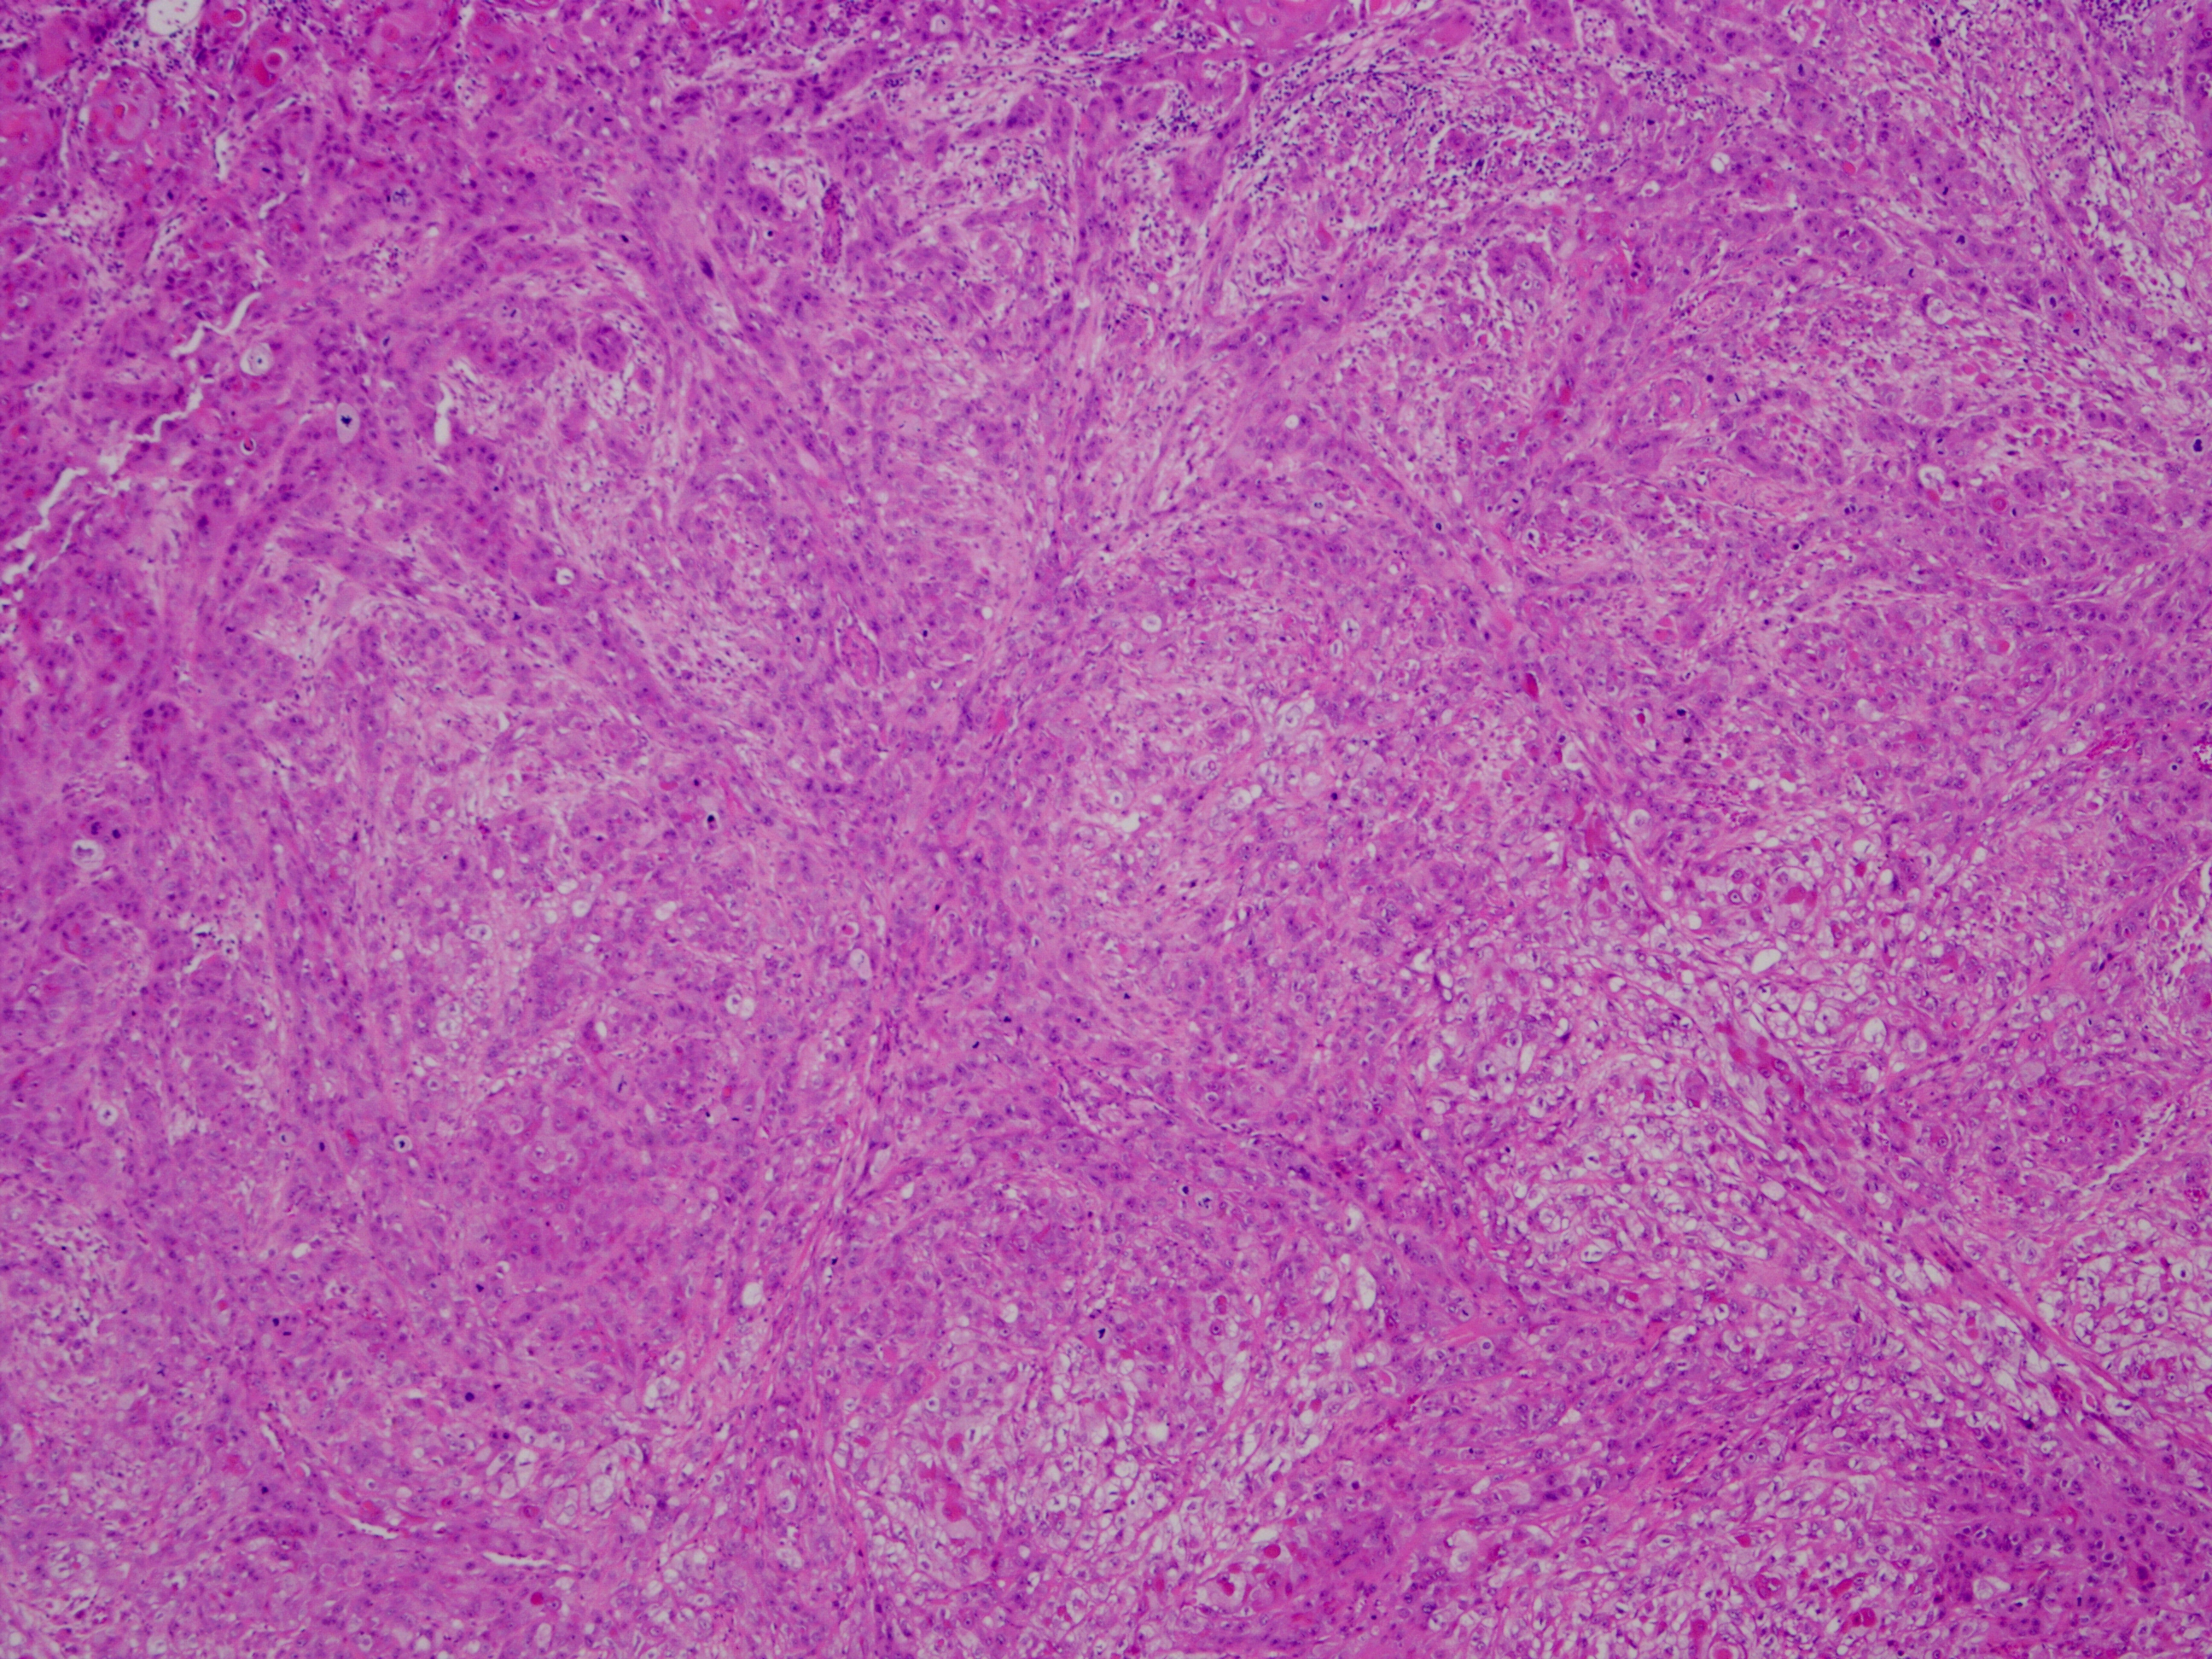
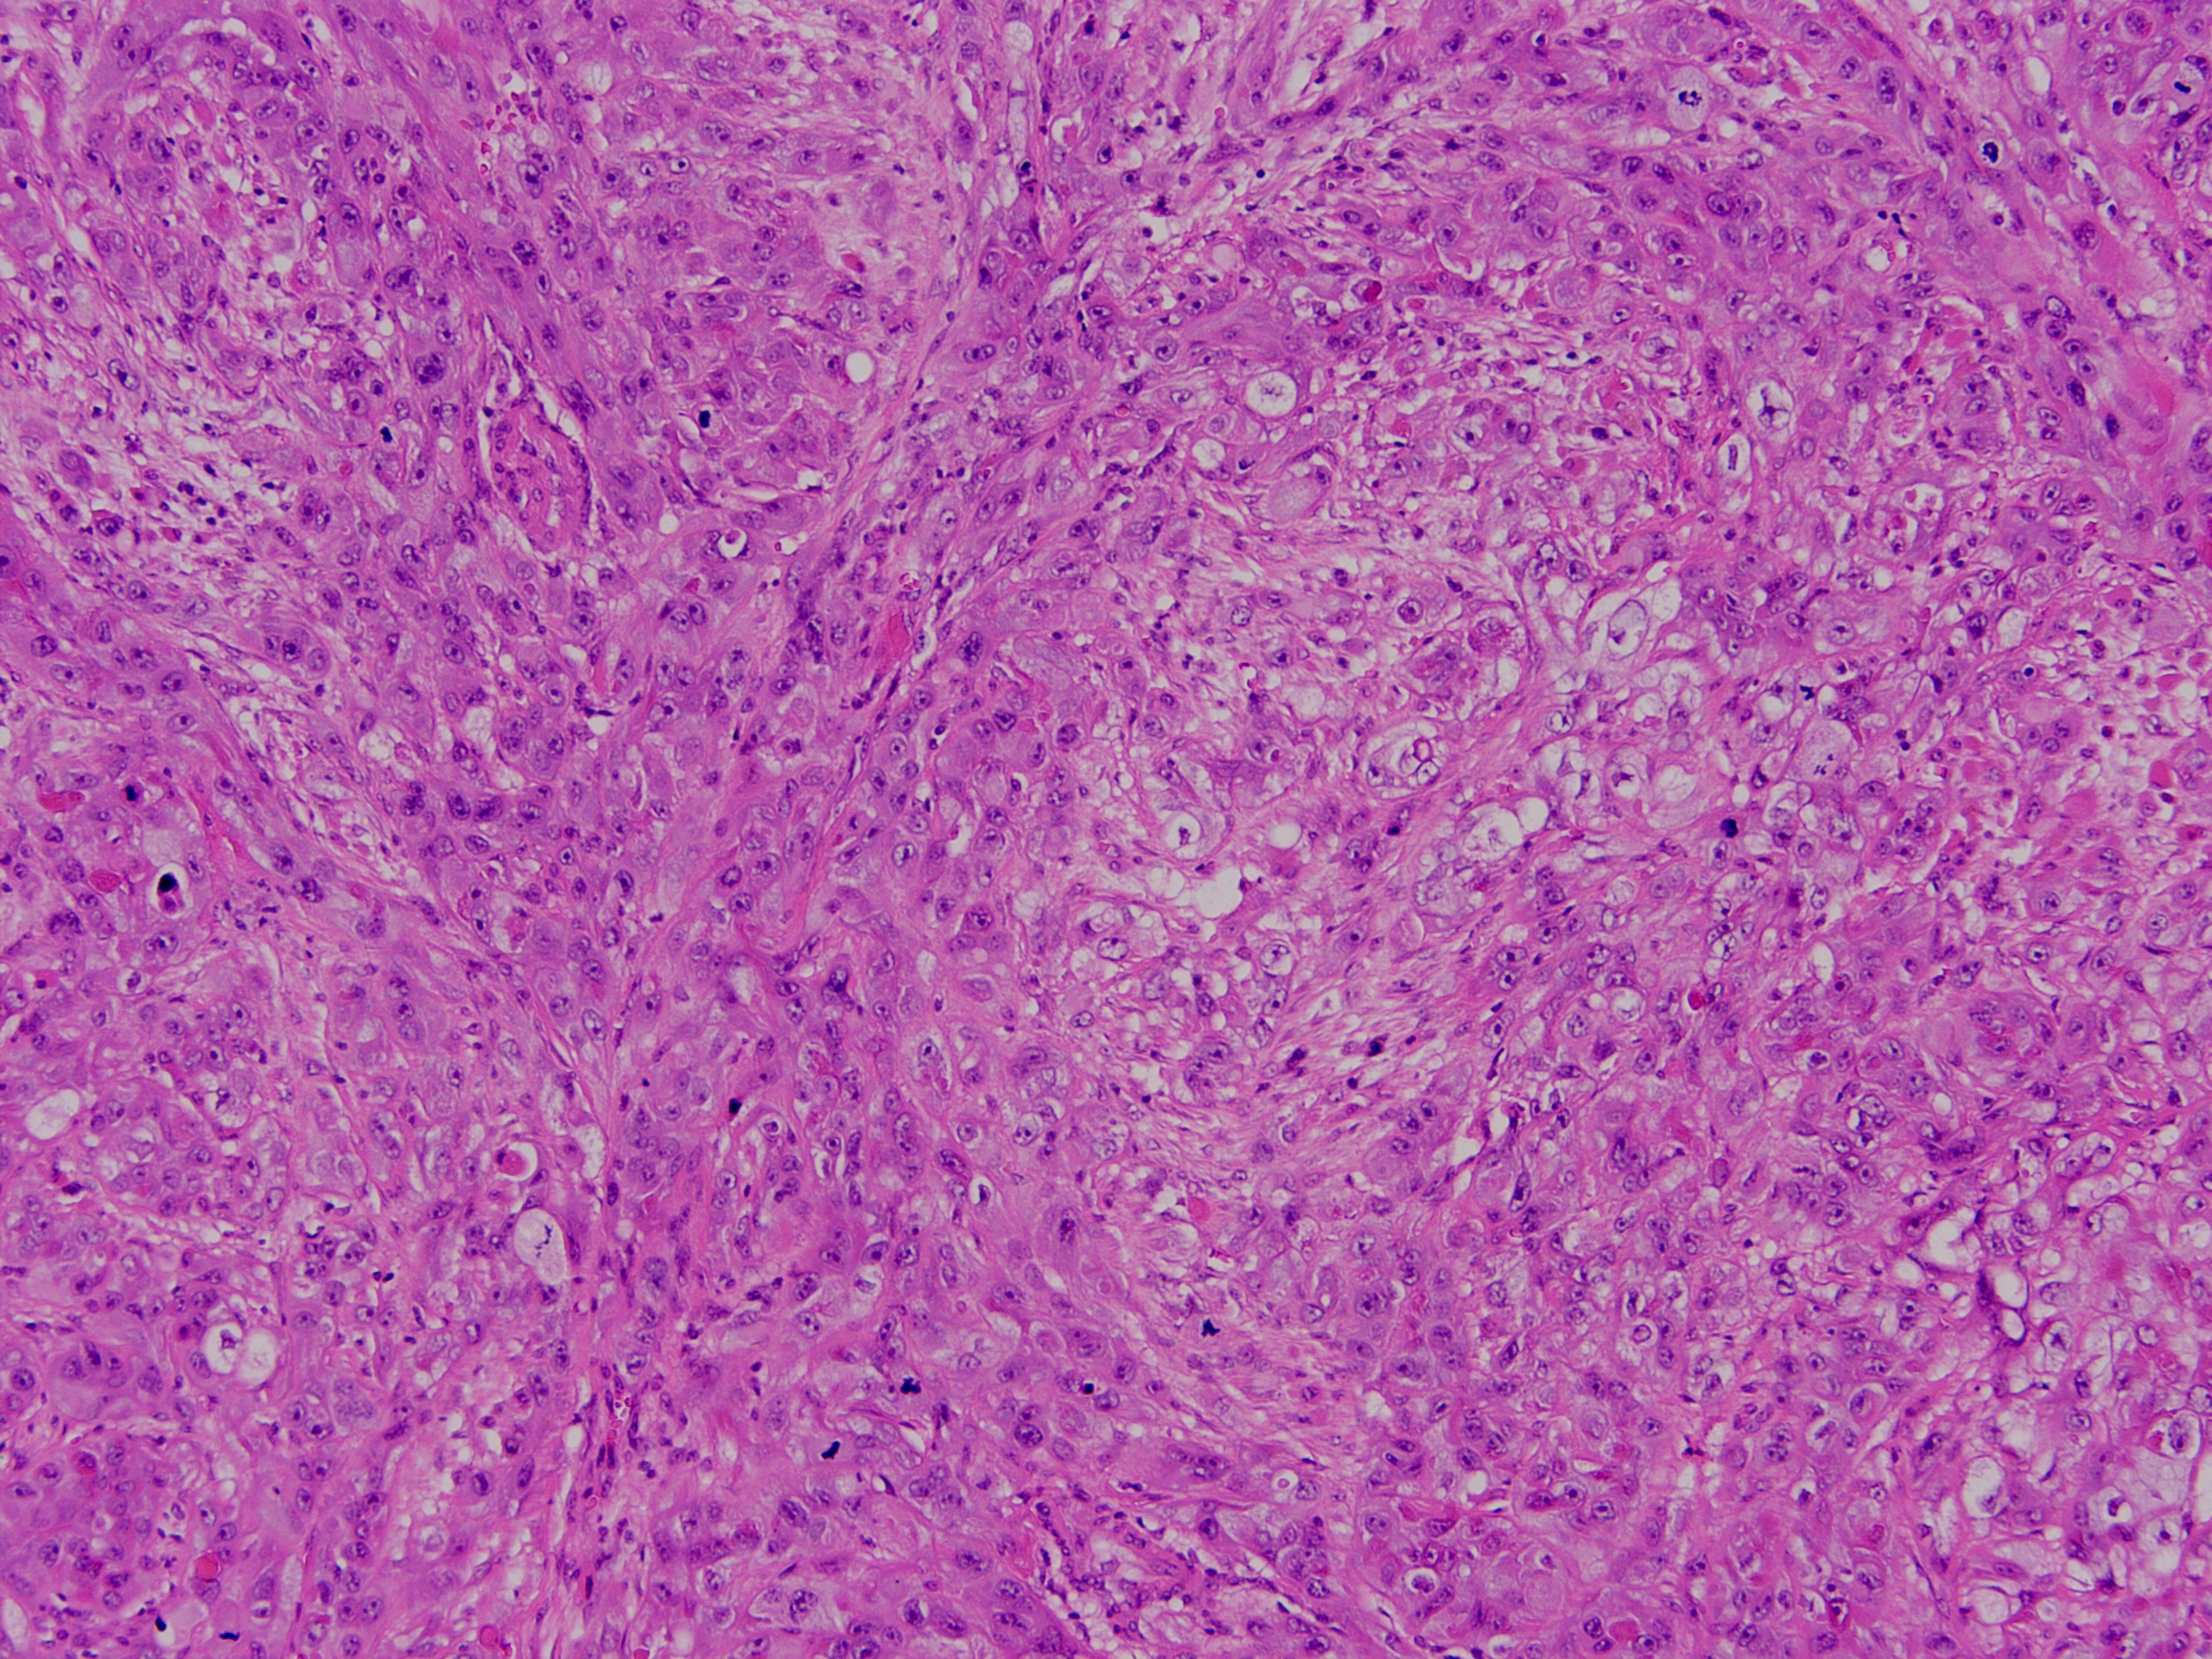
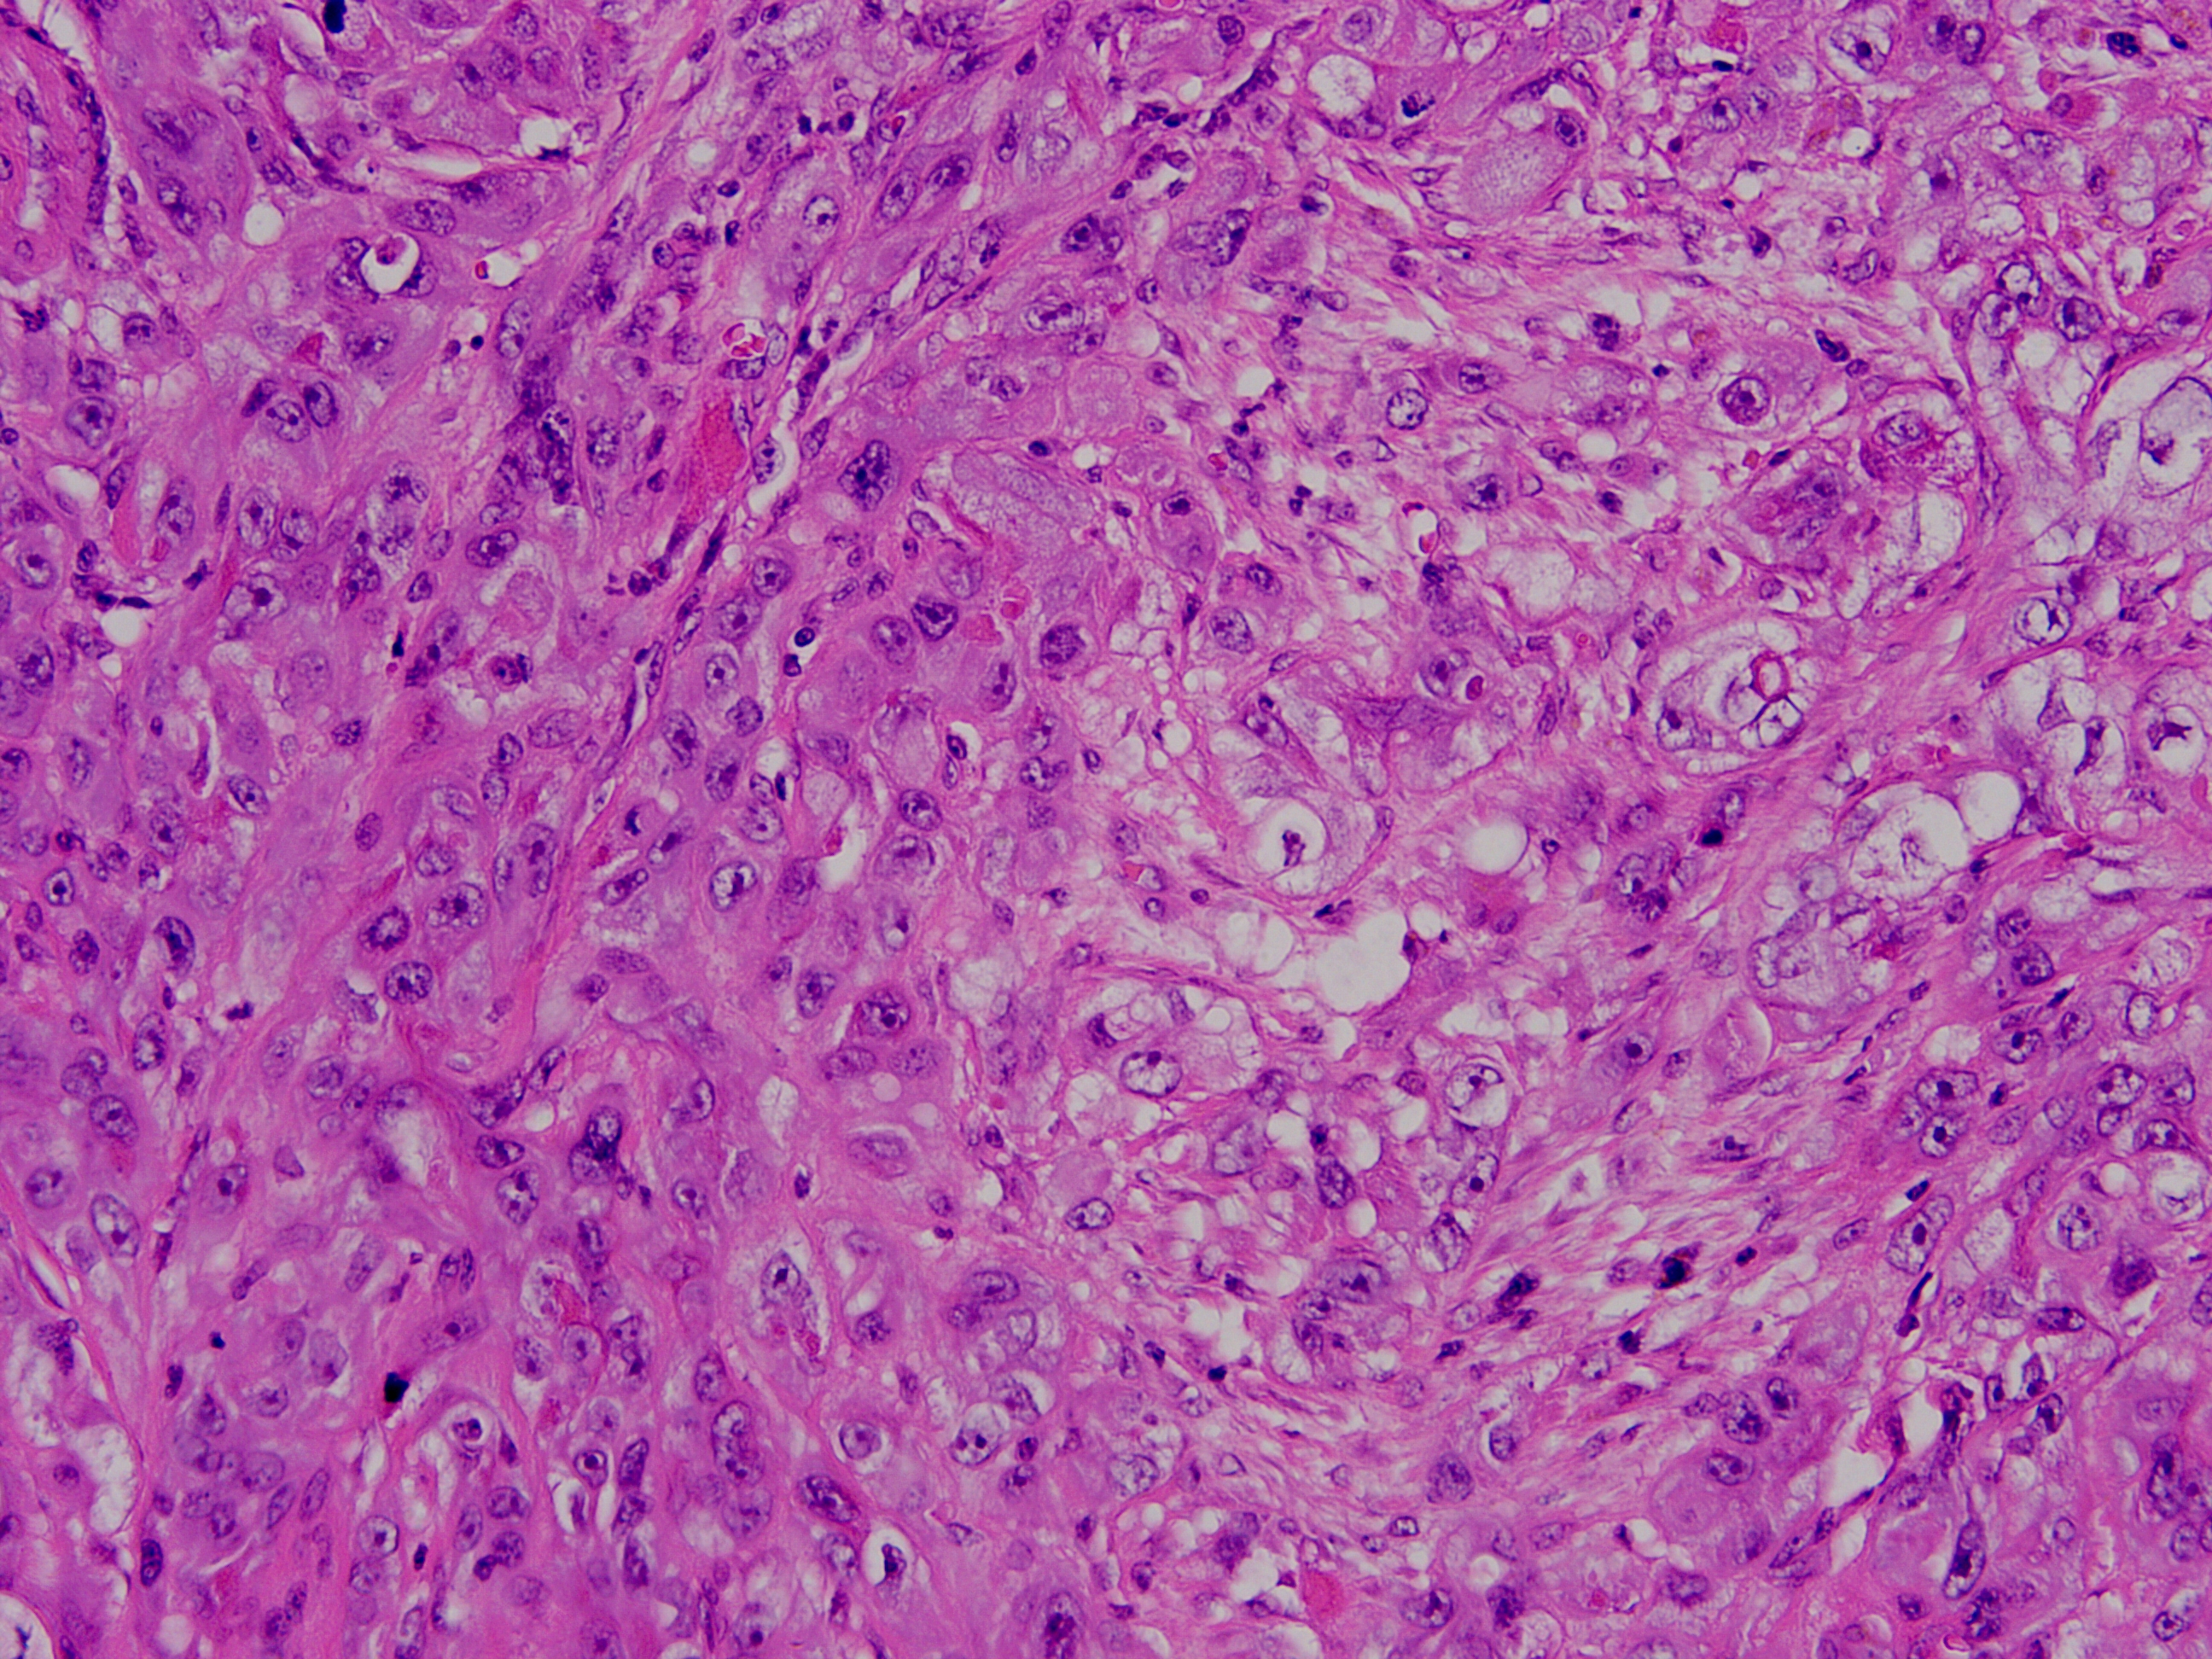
Three views of one area at original magnifications of x40, x100 and x200, in that order: a lesion removed from the tongue, stained with H&E, showing the tumor core.
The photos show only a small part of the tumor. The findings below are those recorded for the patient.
Pathology gave a diagnosis of poorly differentiated oral squamous cell carcinoma. Recorded findings include lymph node metastasis. The record shows no vascular invasion or perineural invasion. The resection margin was clear of tumor.